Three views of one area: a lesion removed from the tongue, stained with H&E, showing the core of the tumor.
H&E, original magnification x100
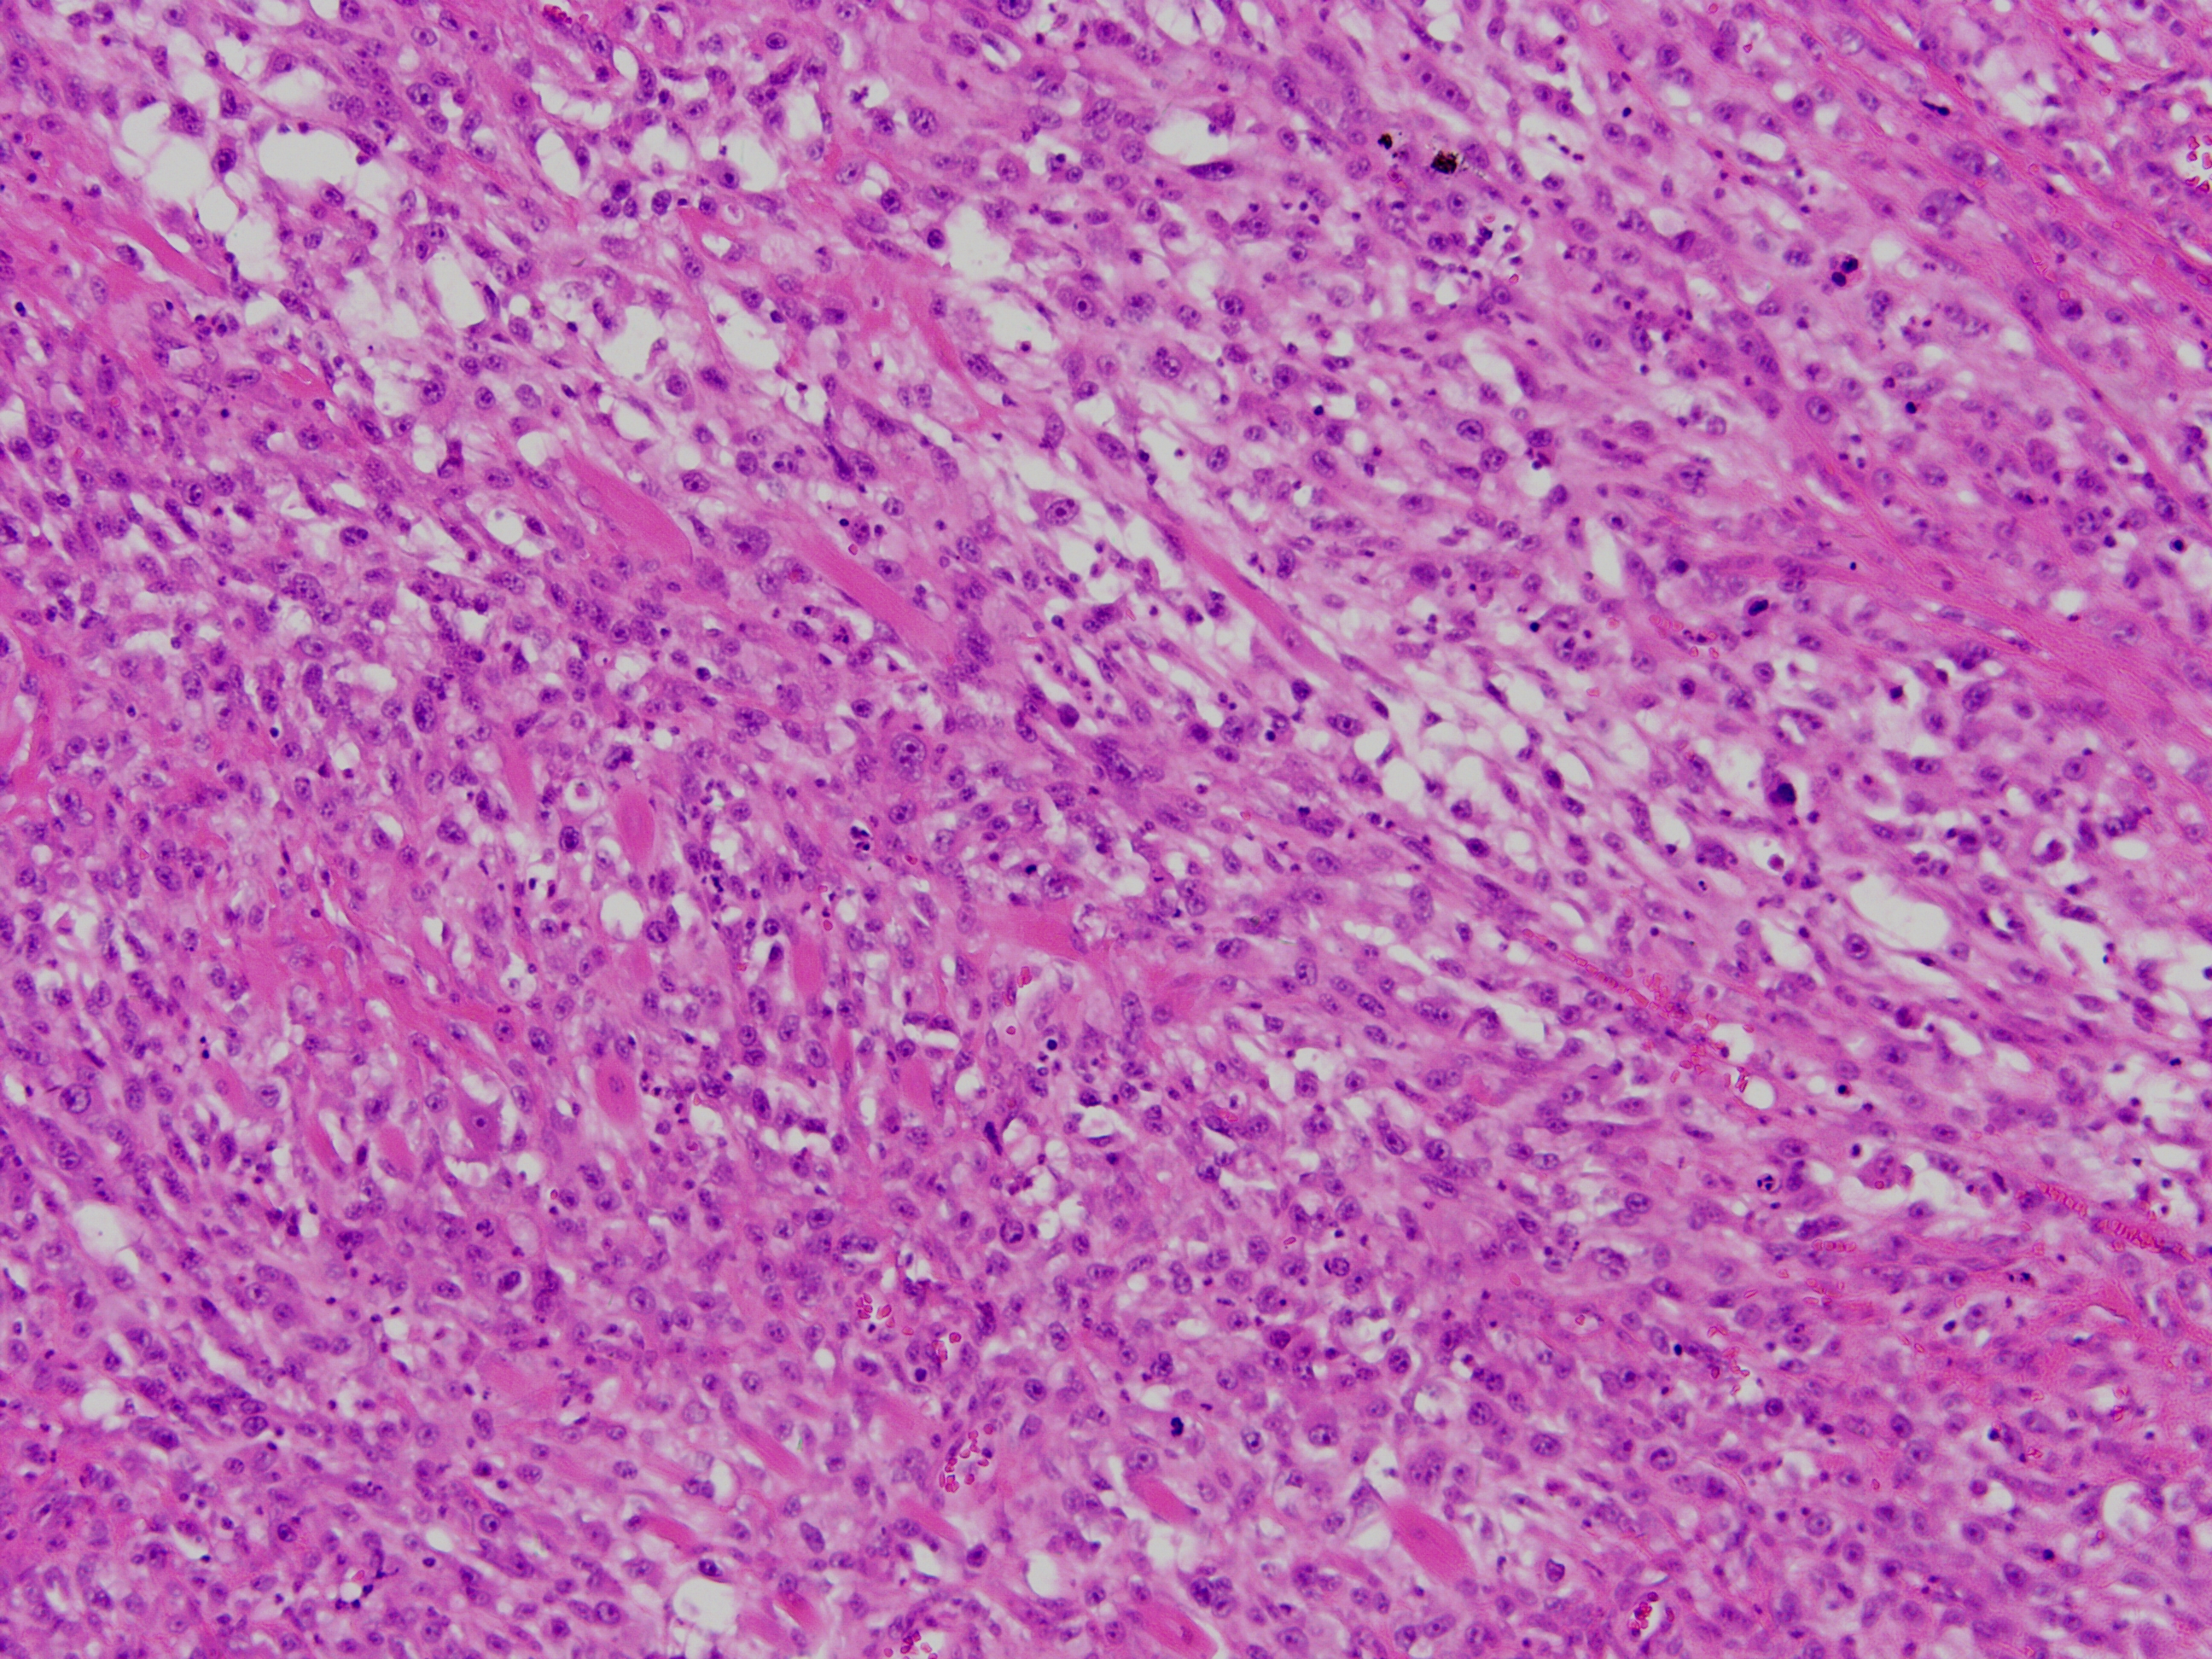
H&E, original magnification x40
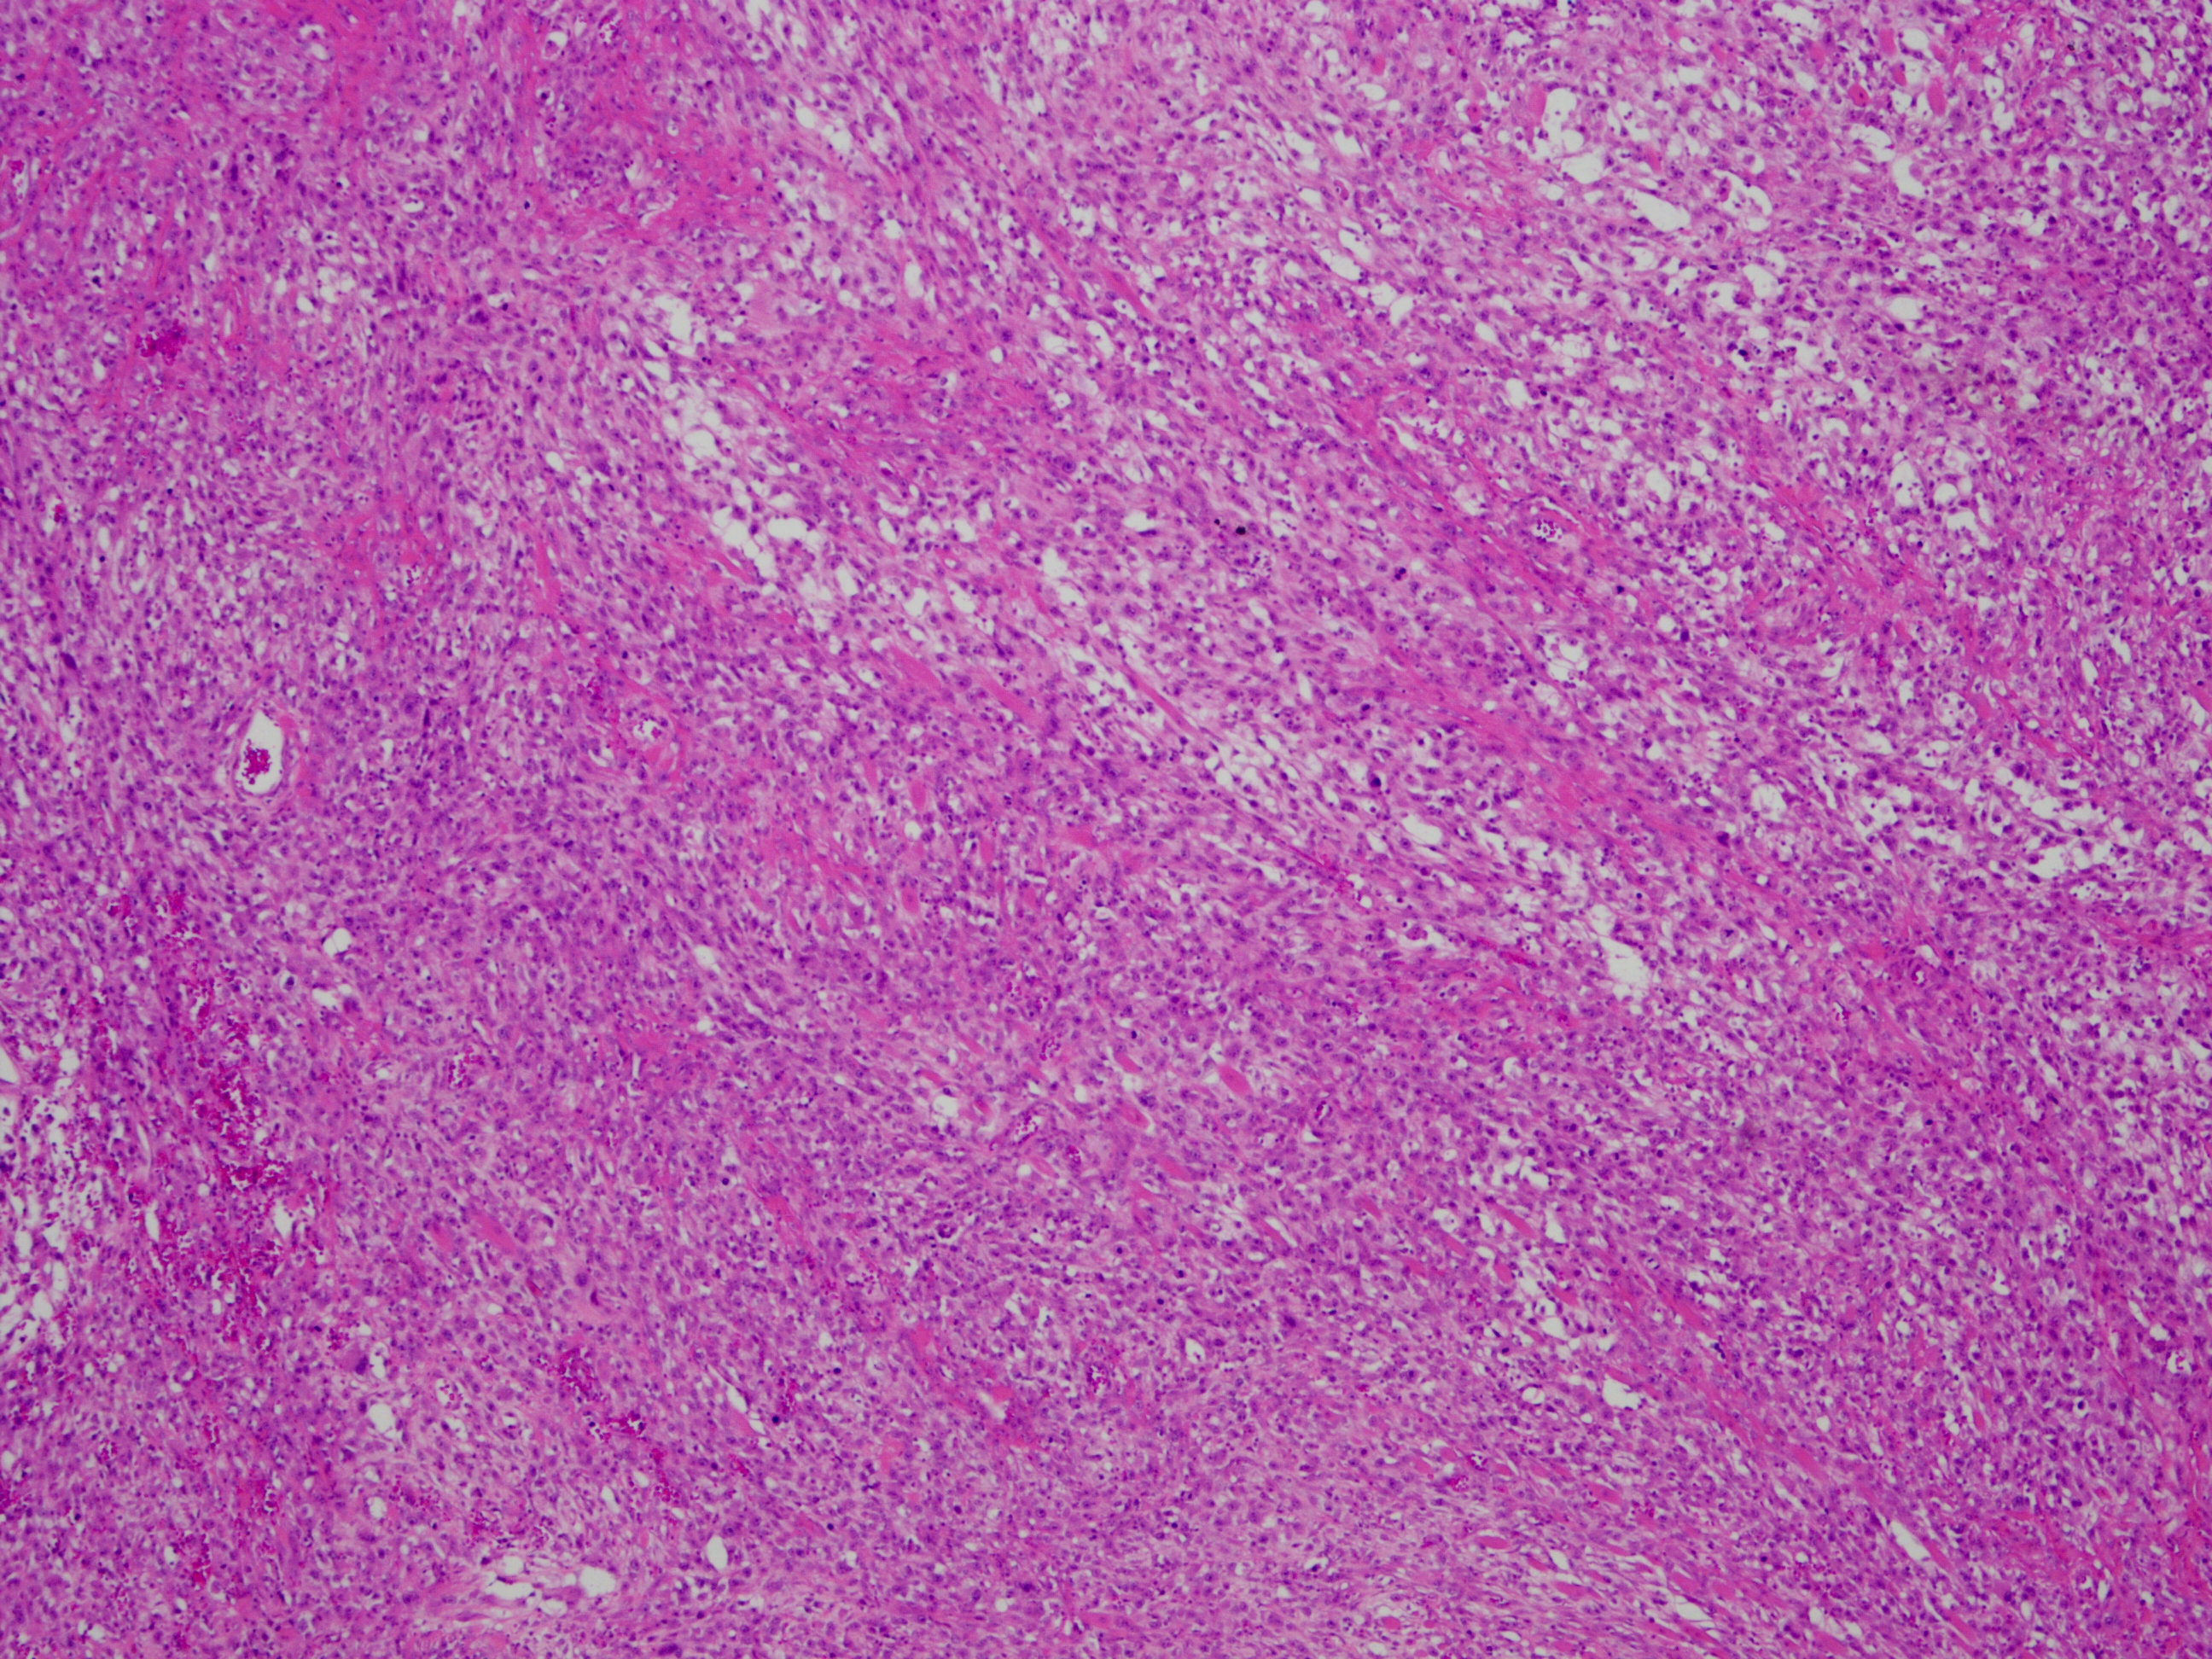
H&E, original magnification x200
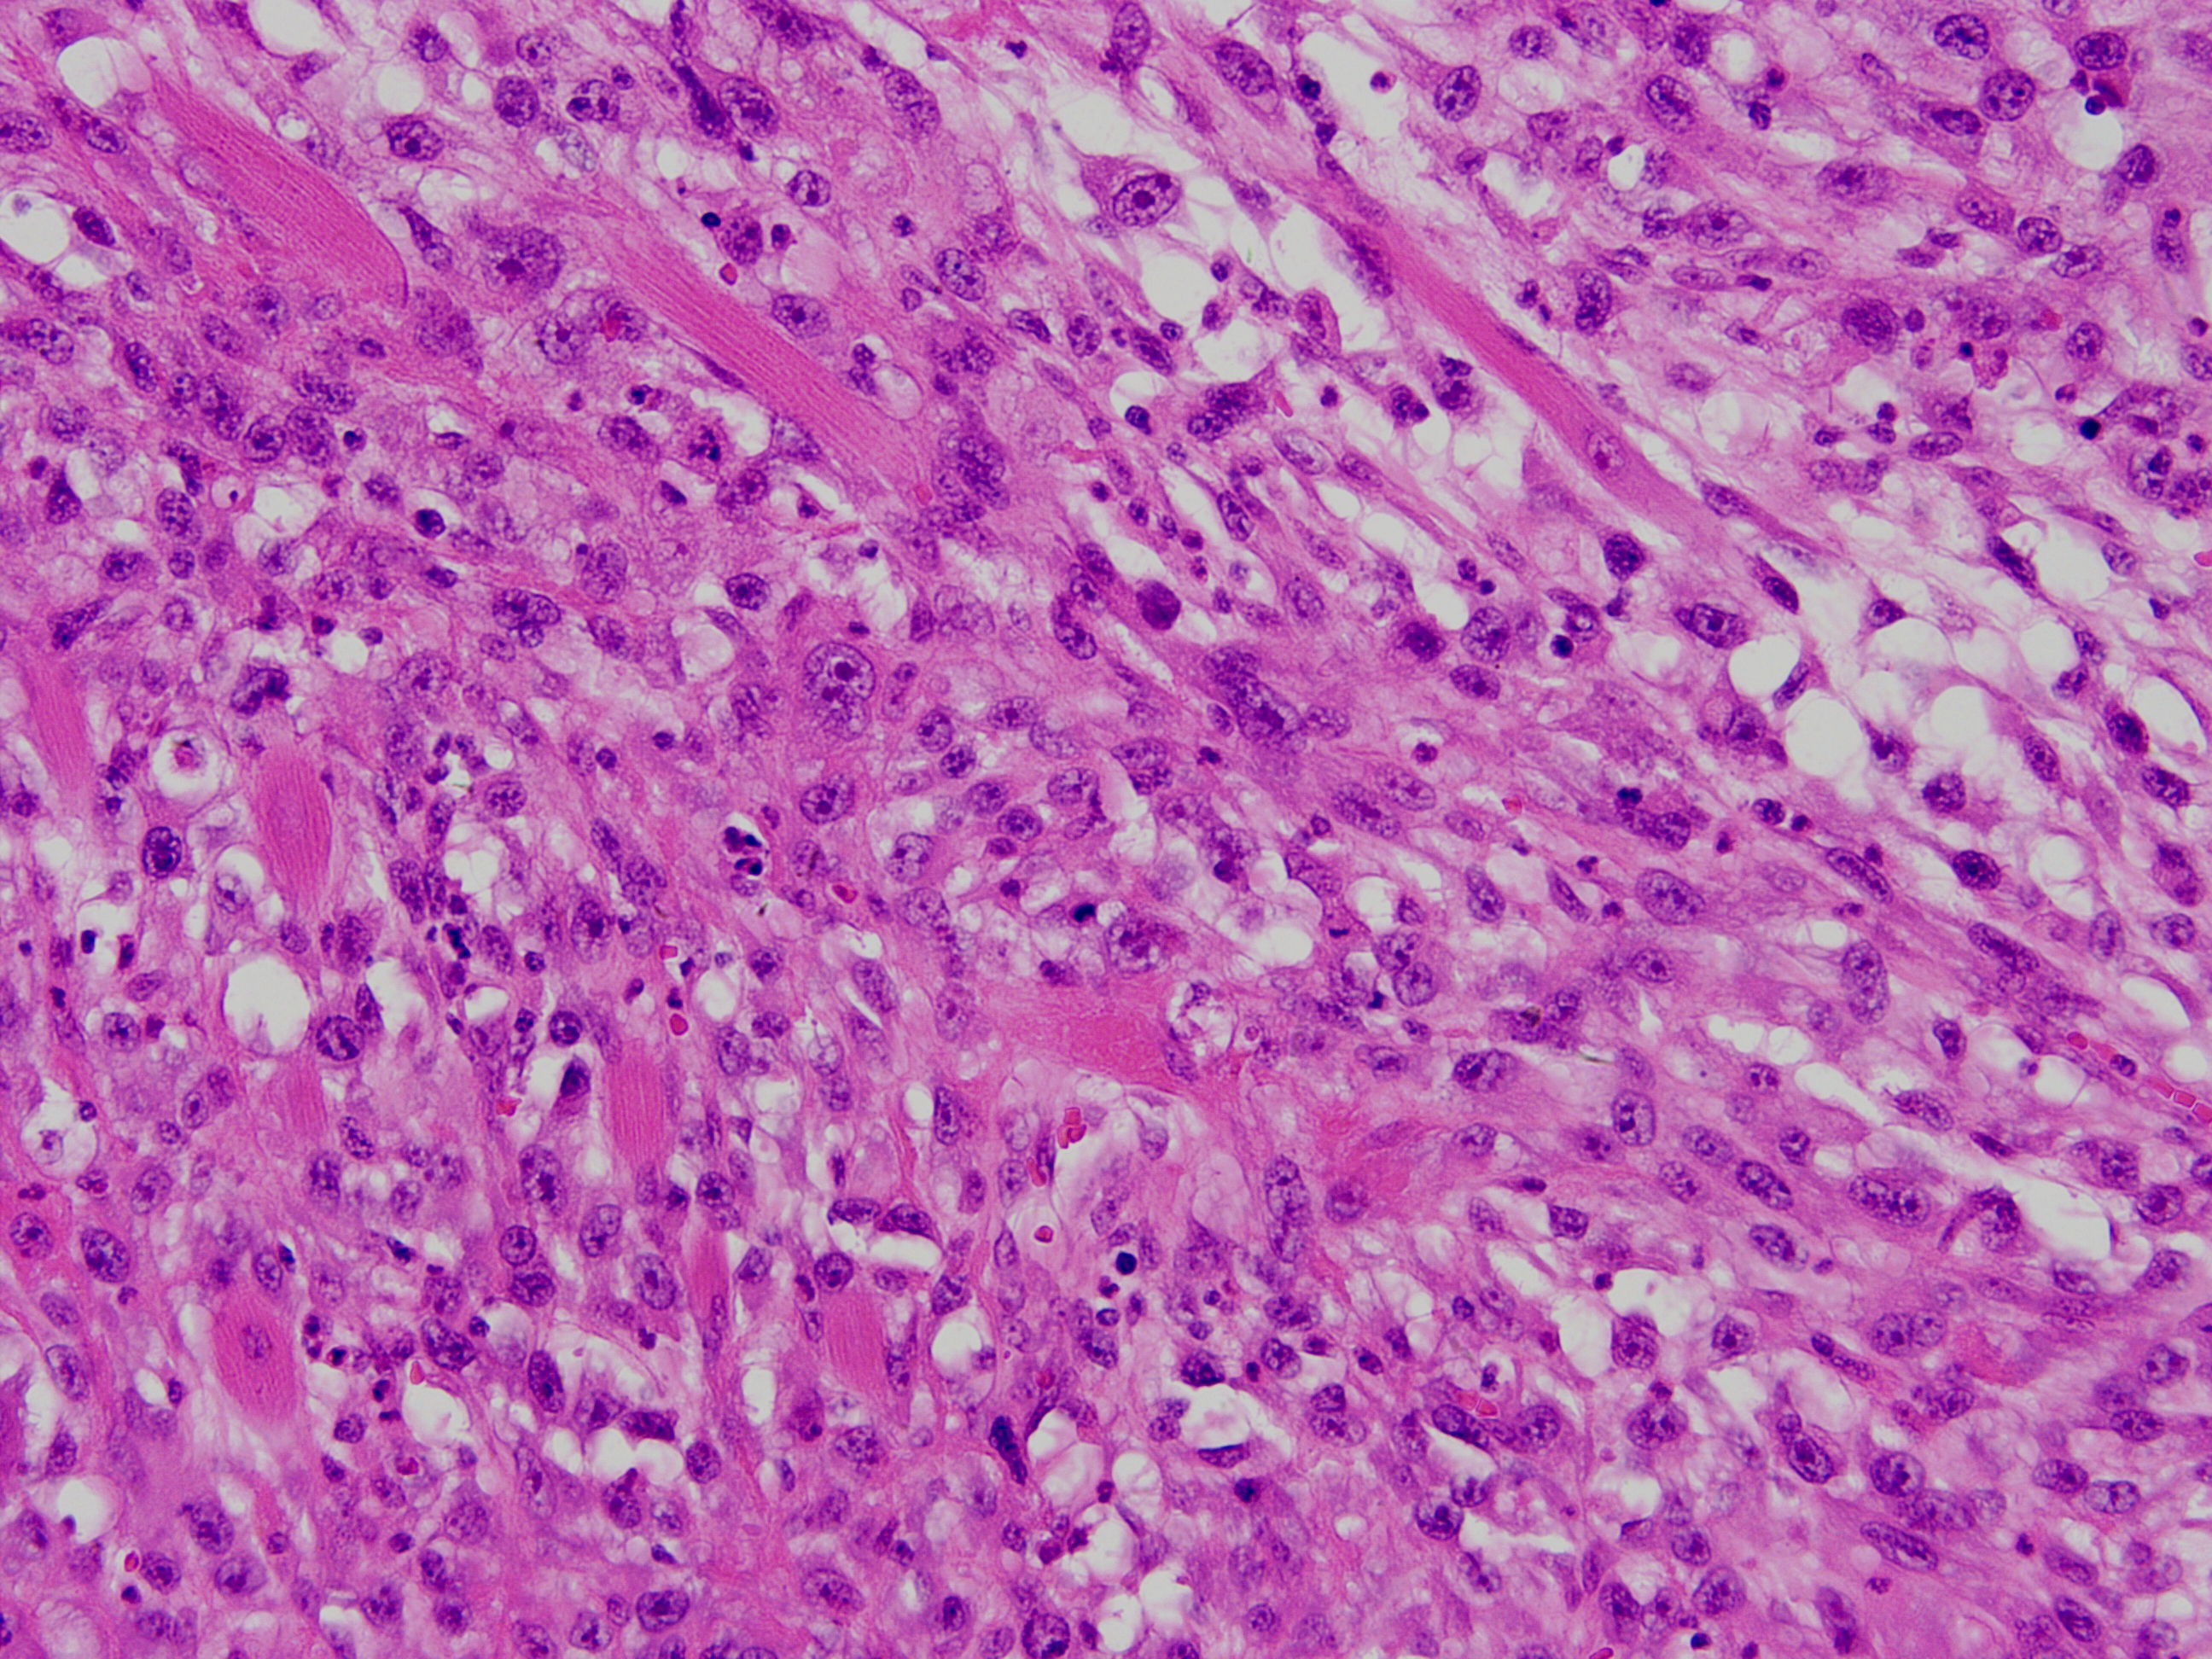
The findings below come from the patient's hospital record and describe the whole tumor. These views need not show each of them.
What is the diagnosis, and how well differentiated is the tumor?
Poorly differentiated squamous cell carcinoma (G3).
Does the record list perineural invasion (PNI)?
No, none was recorded.
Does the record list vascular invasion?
No, none was recorded.
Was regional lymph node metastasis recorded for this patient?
Yes, this was recorded.
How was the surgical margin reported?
Negative.